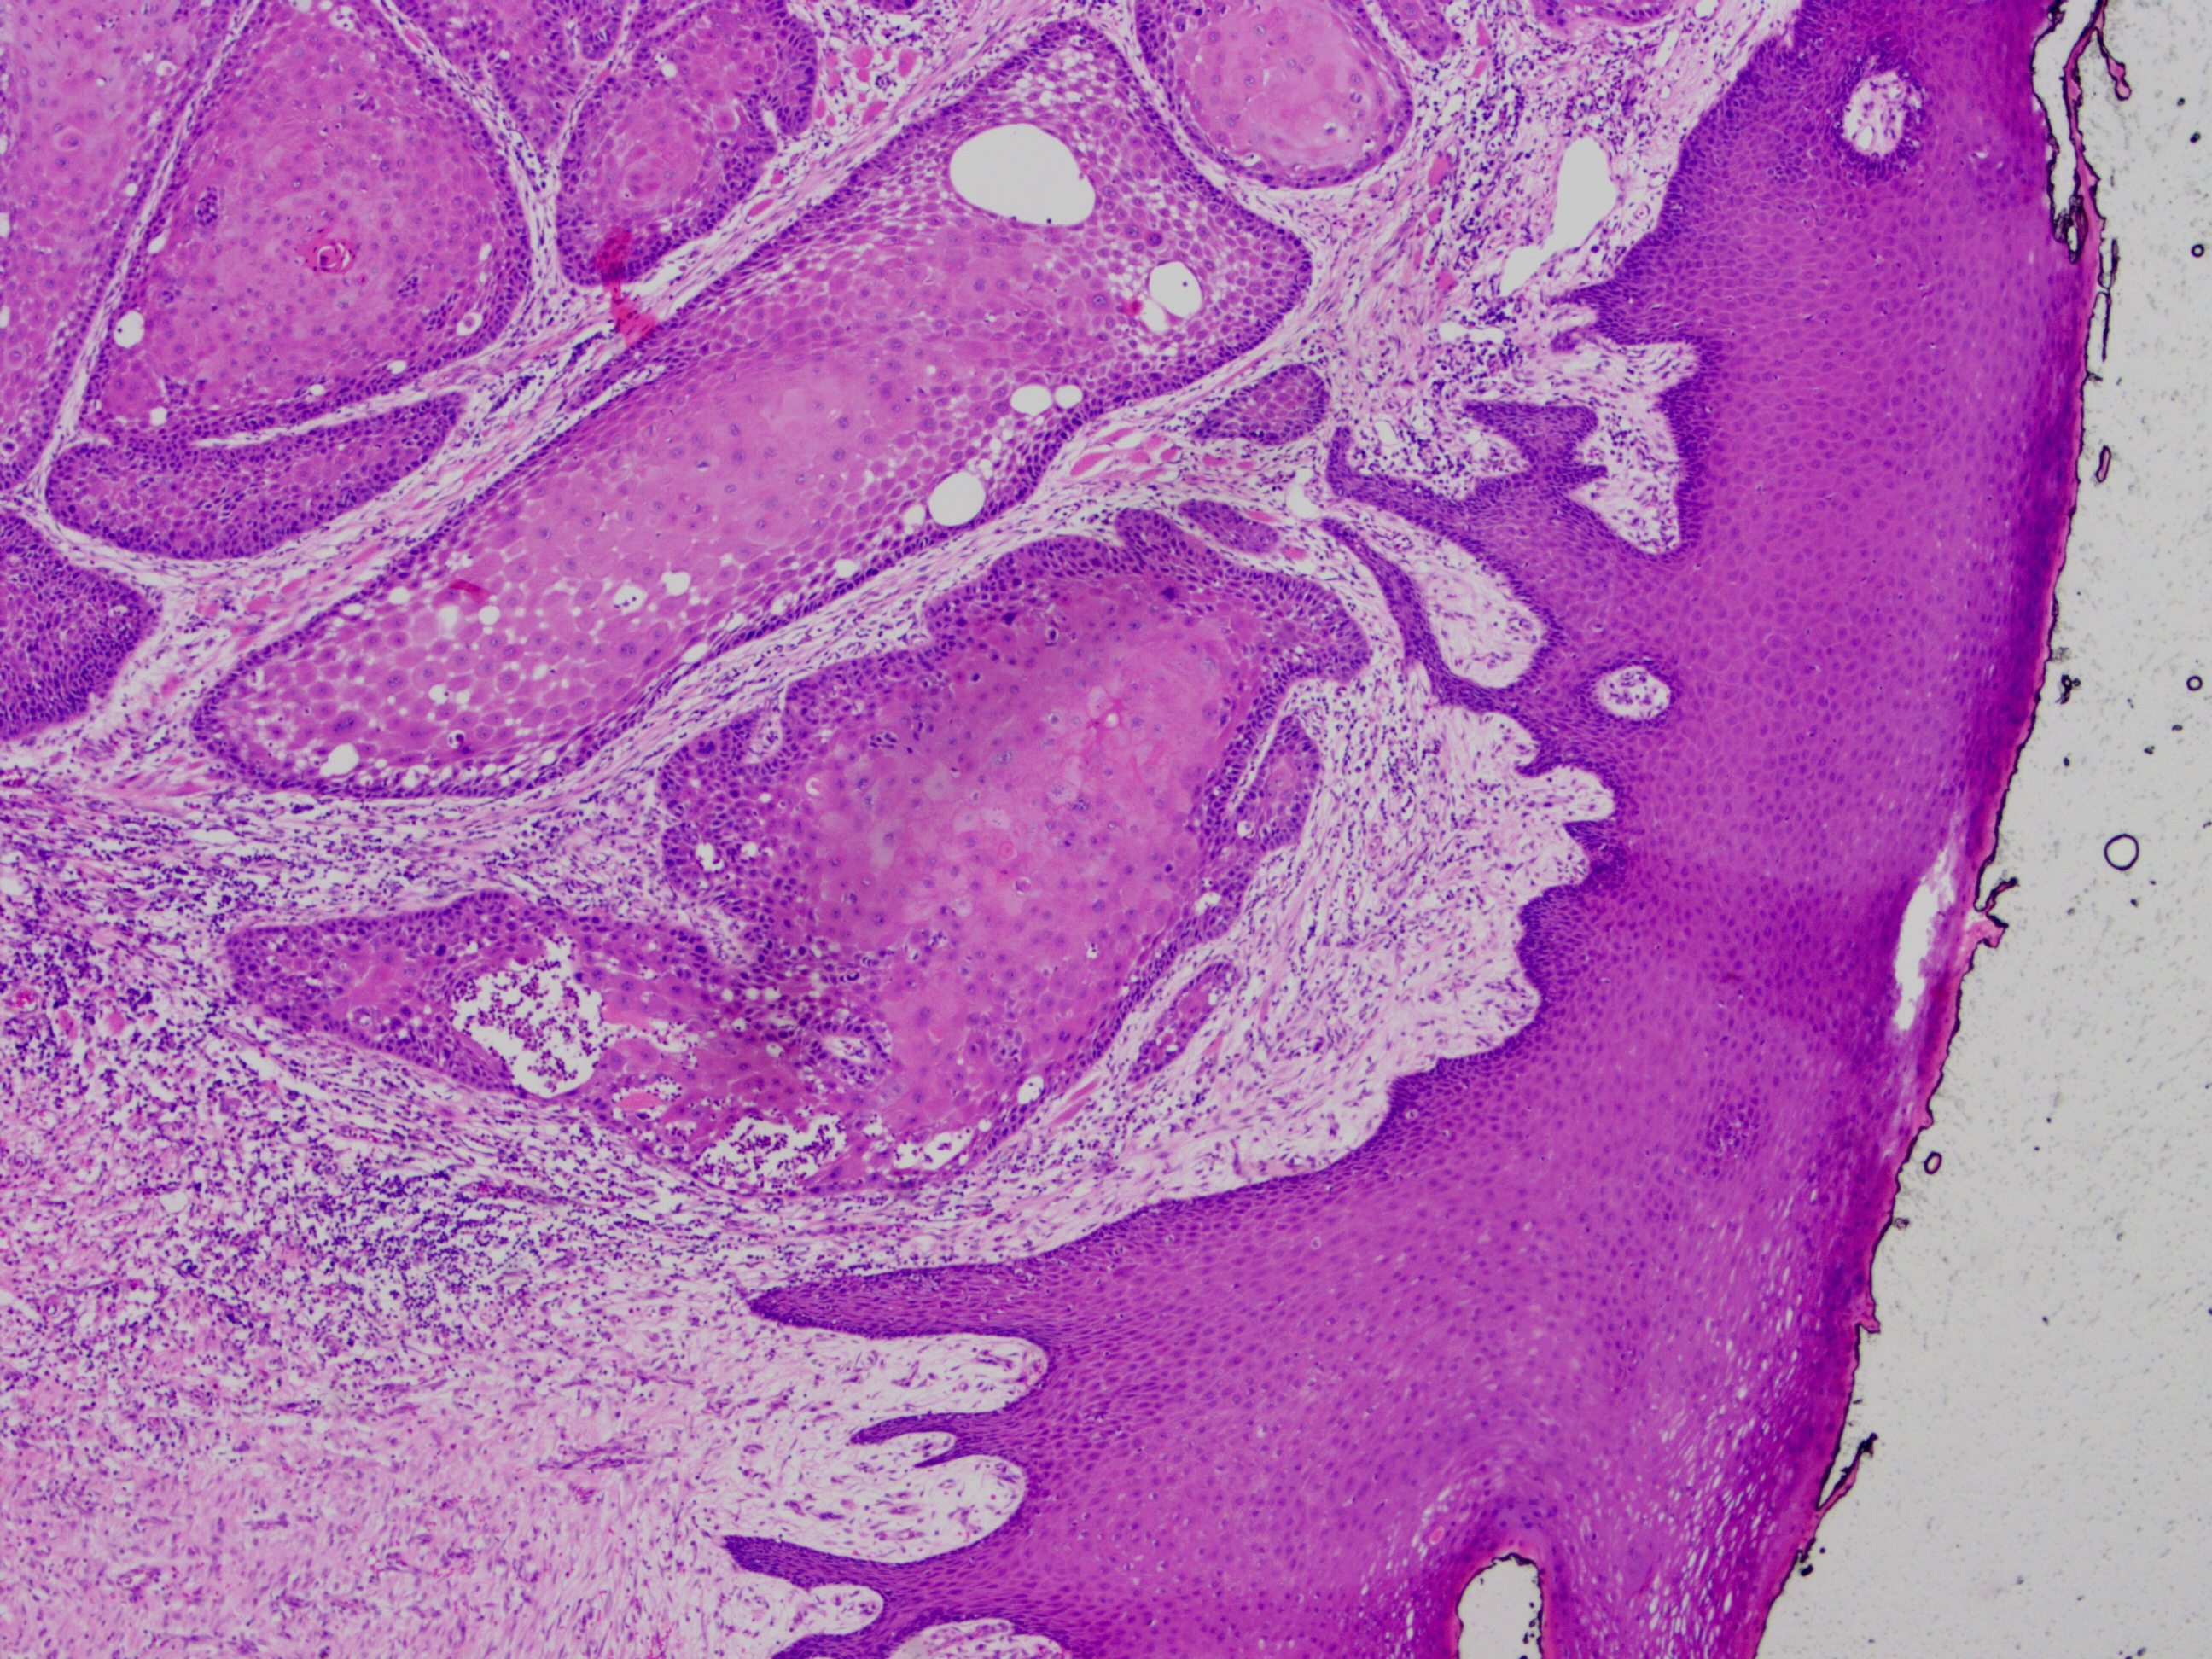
Above: 4× objective.
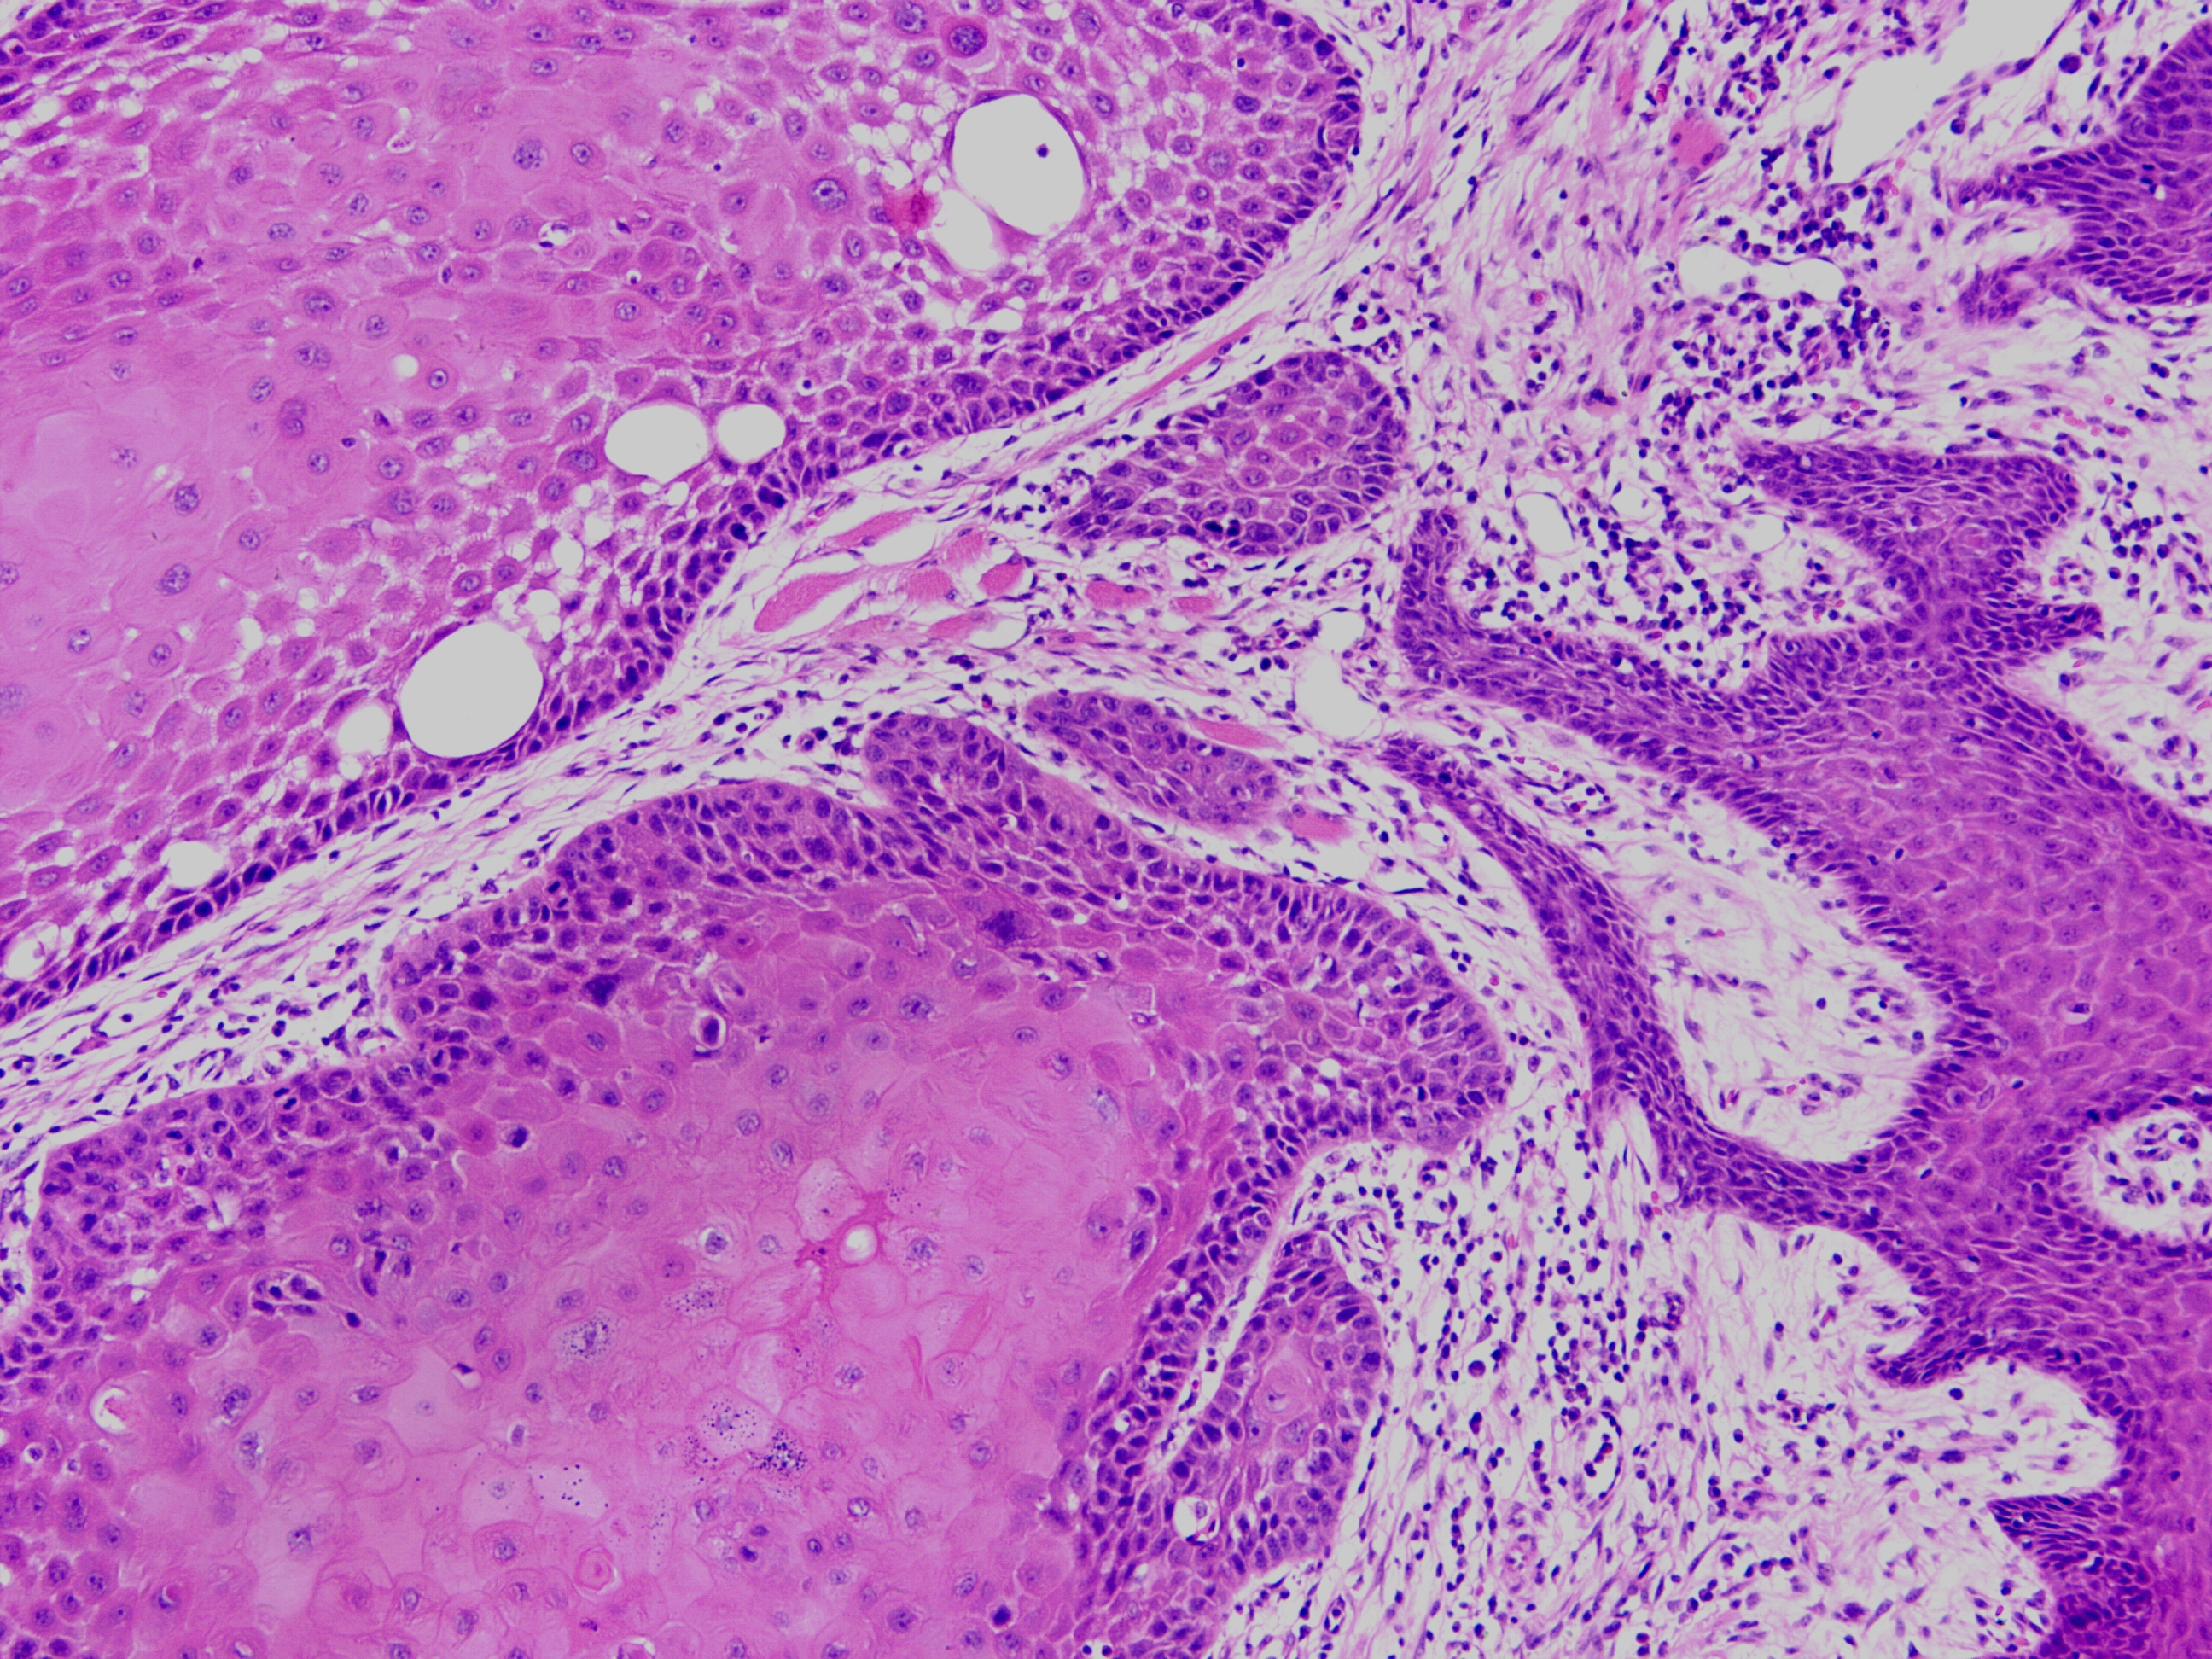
Above: 10× objective.
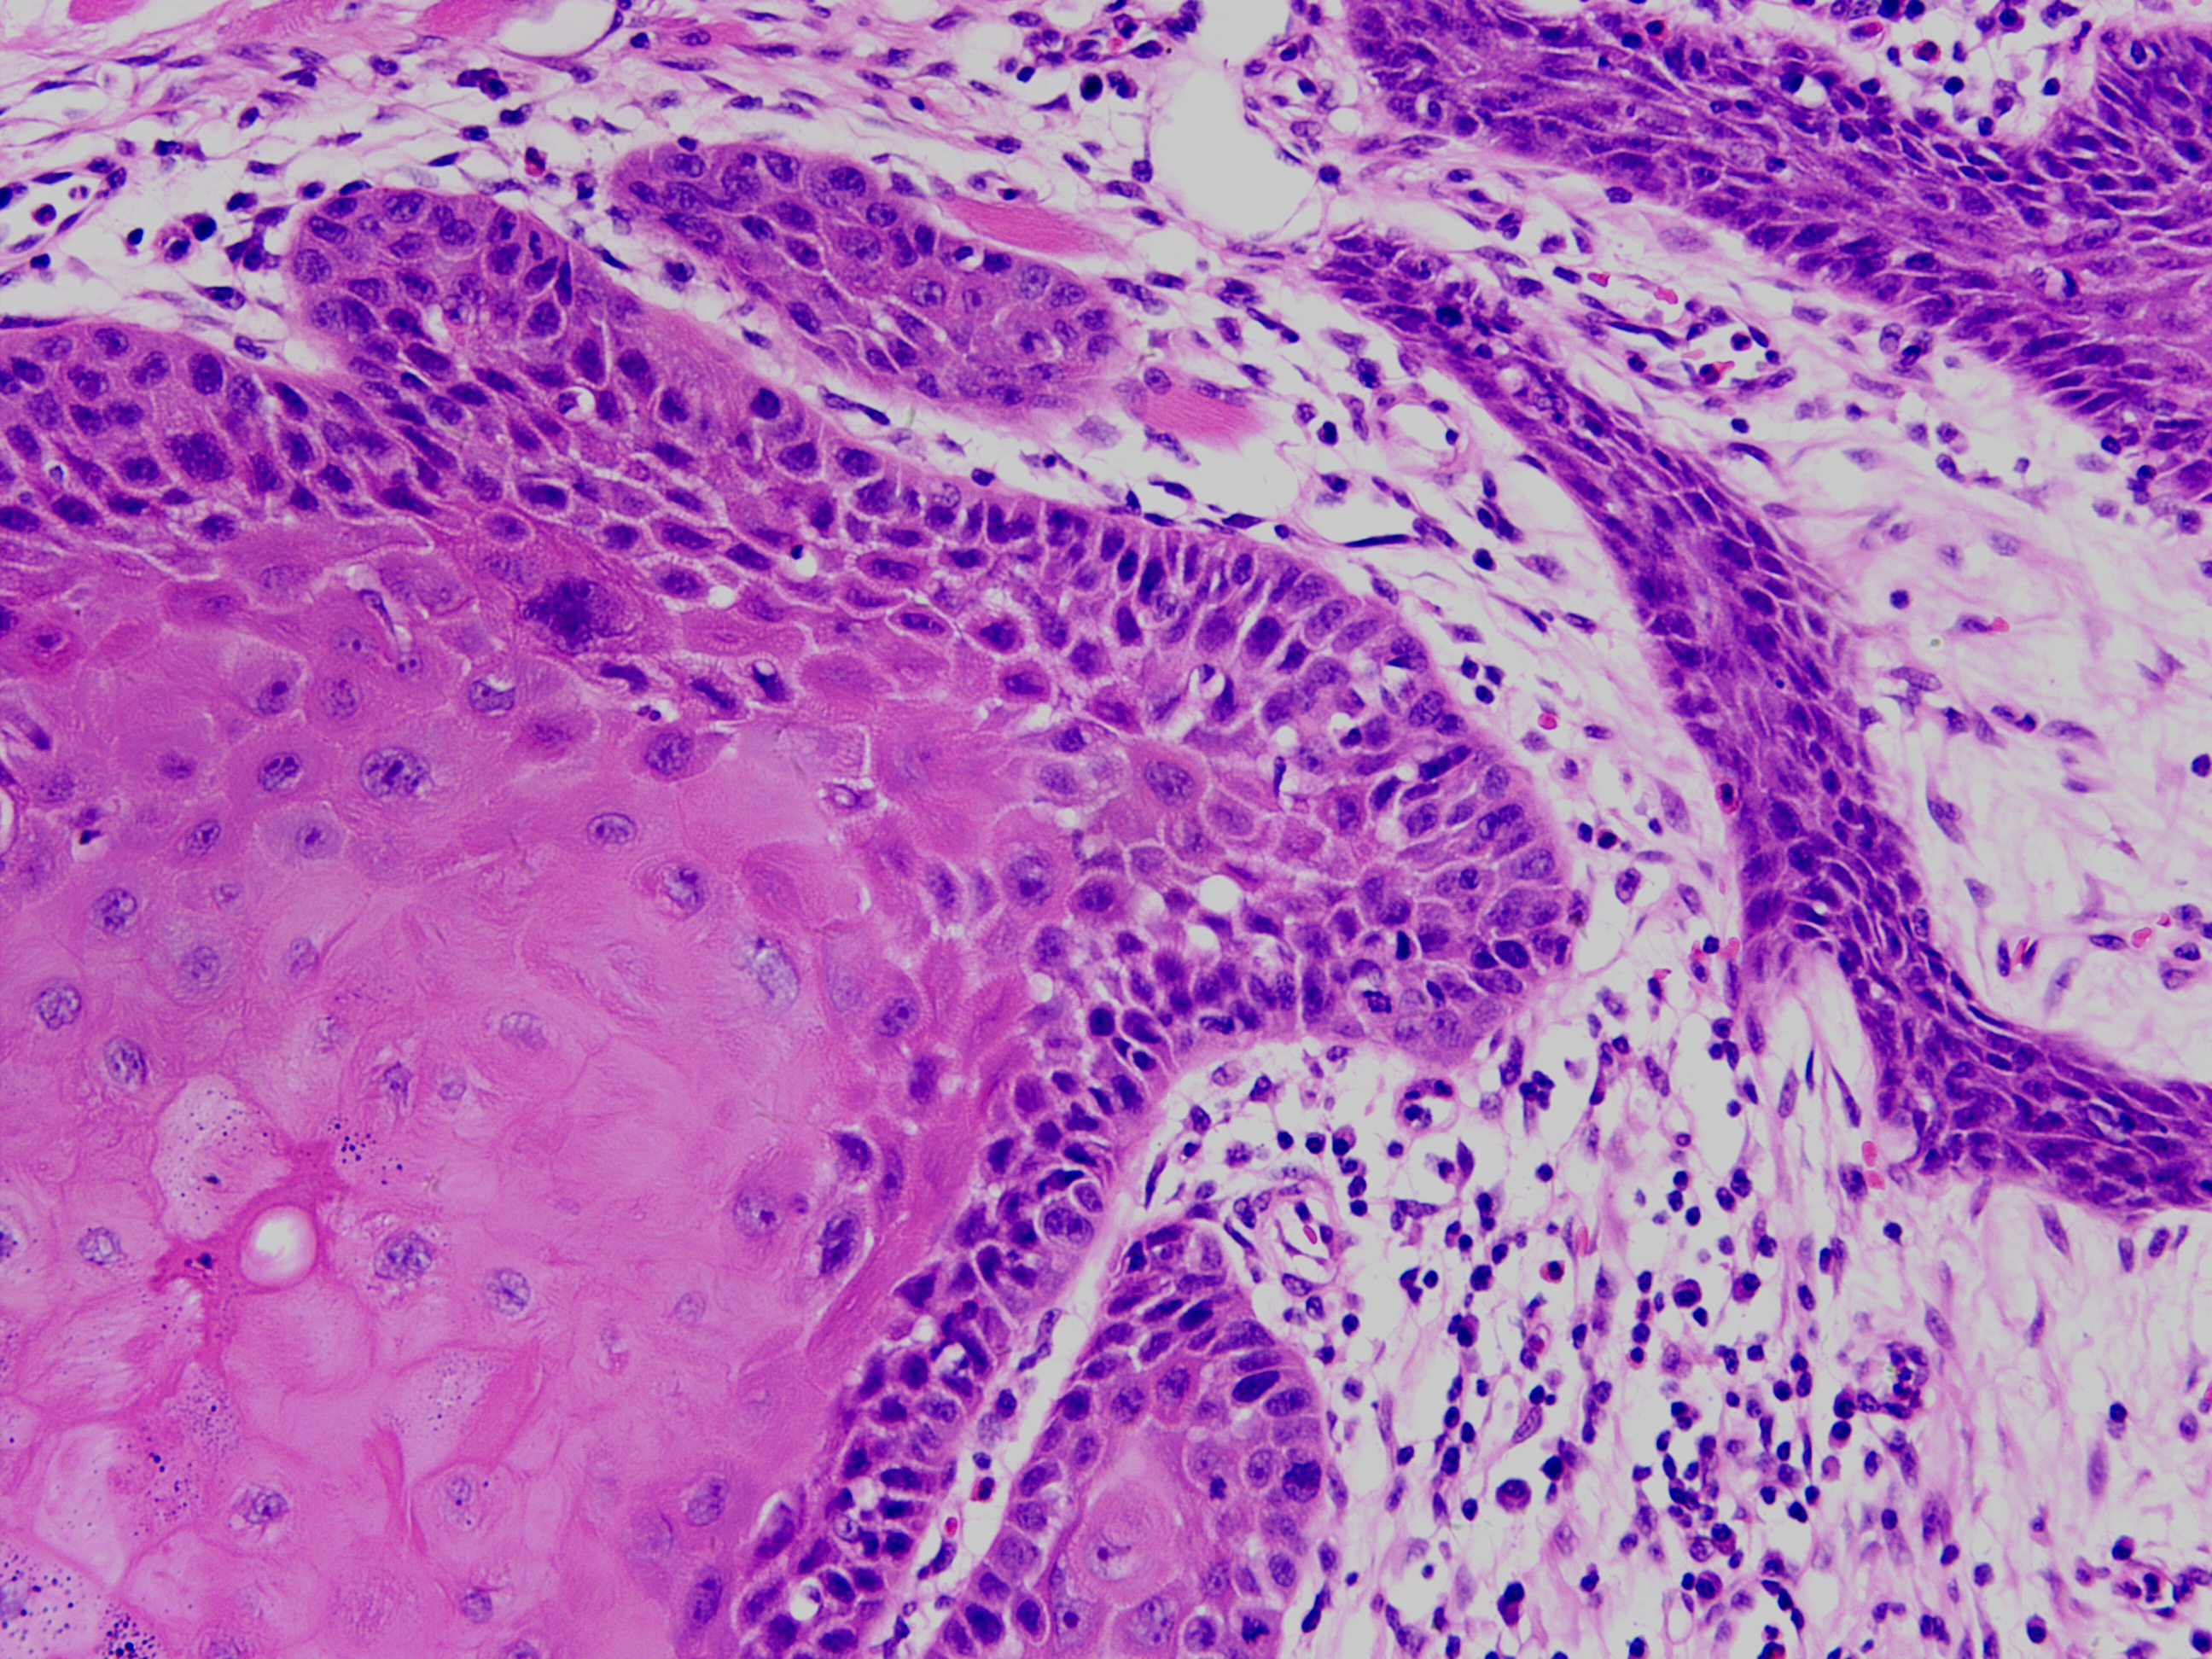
Above: 20× objective.
Formalin-fixed, paraffin-embedded tissue from the tongue, stained with H&E; three views of one area from the lesion.
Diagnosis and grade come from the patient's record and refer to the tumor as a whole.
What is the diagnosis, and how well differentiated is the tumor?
Oral squamous cell carcinoma, moderately differentiated.